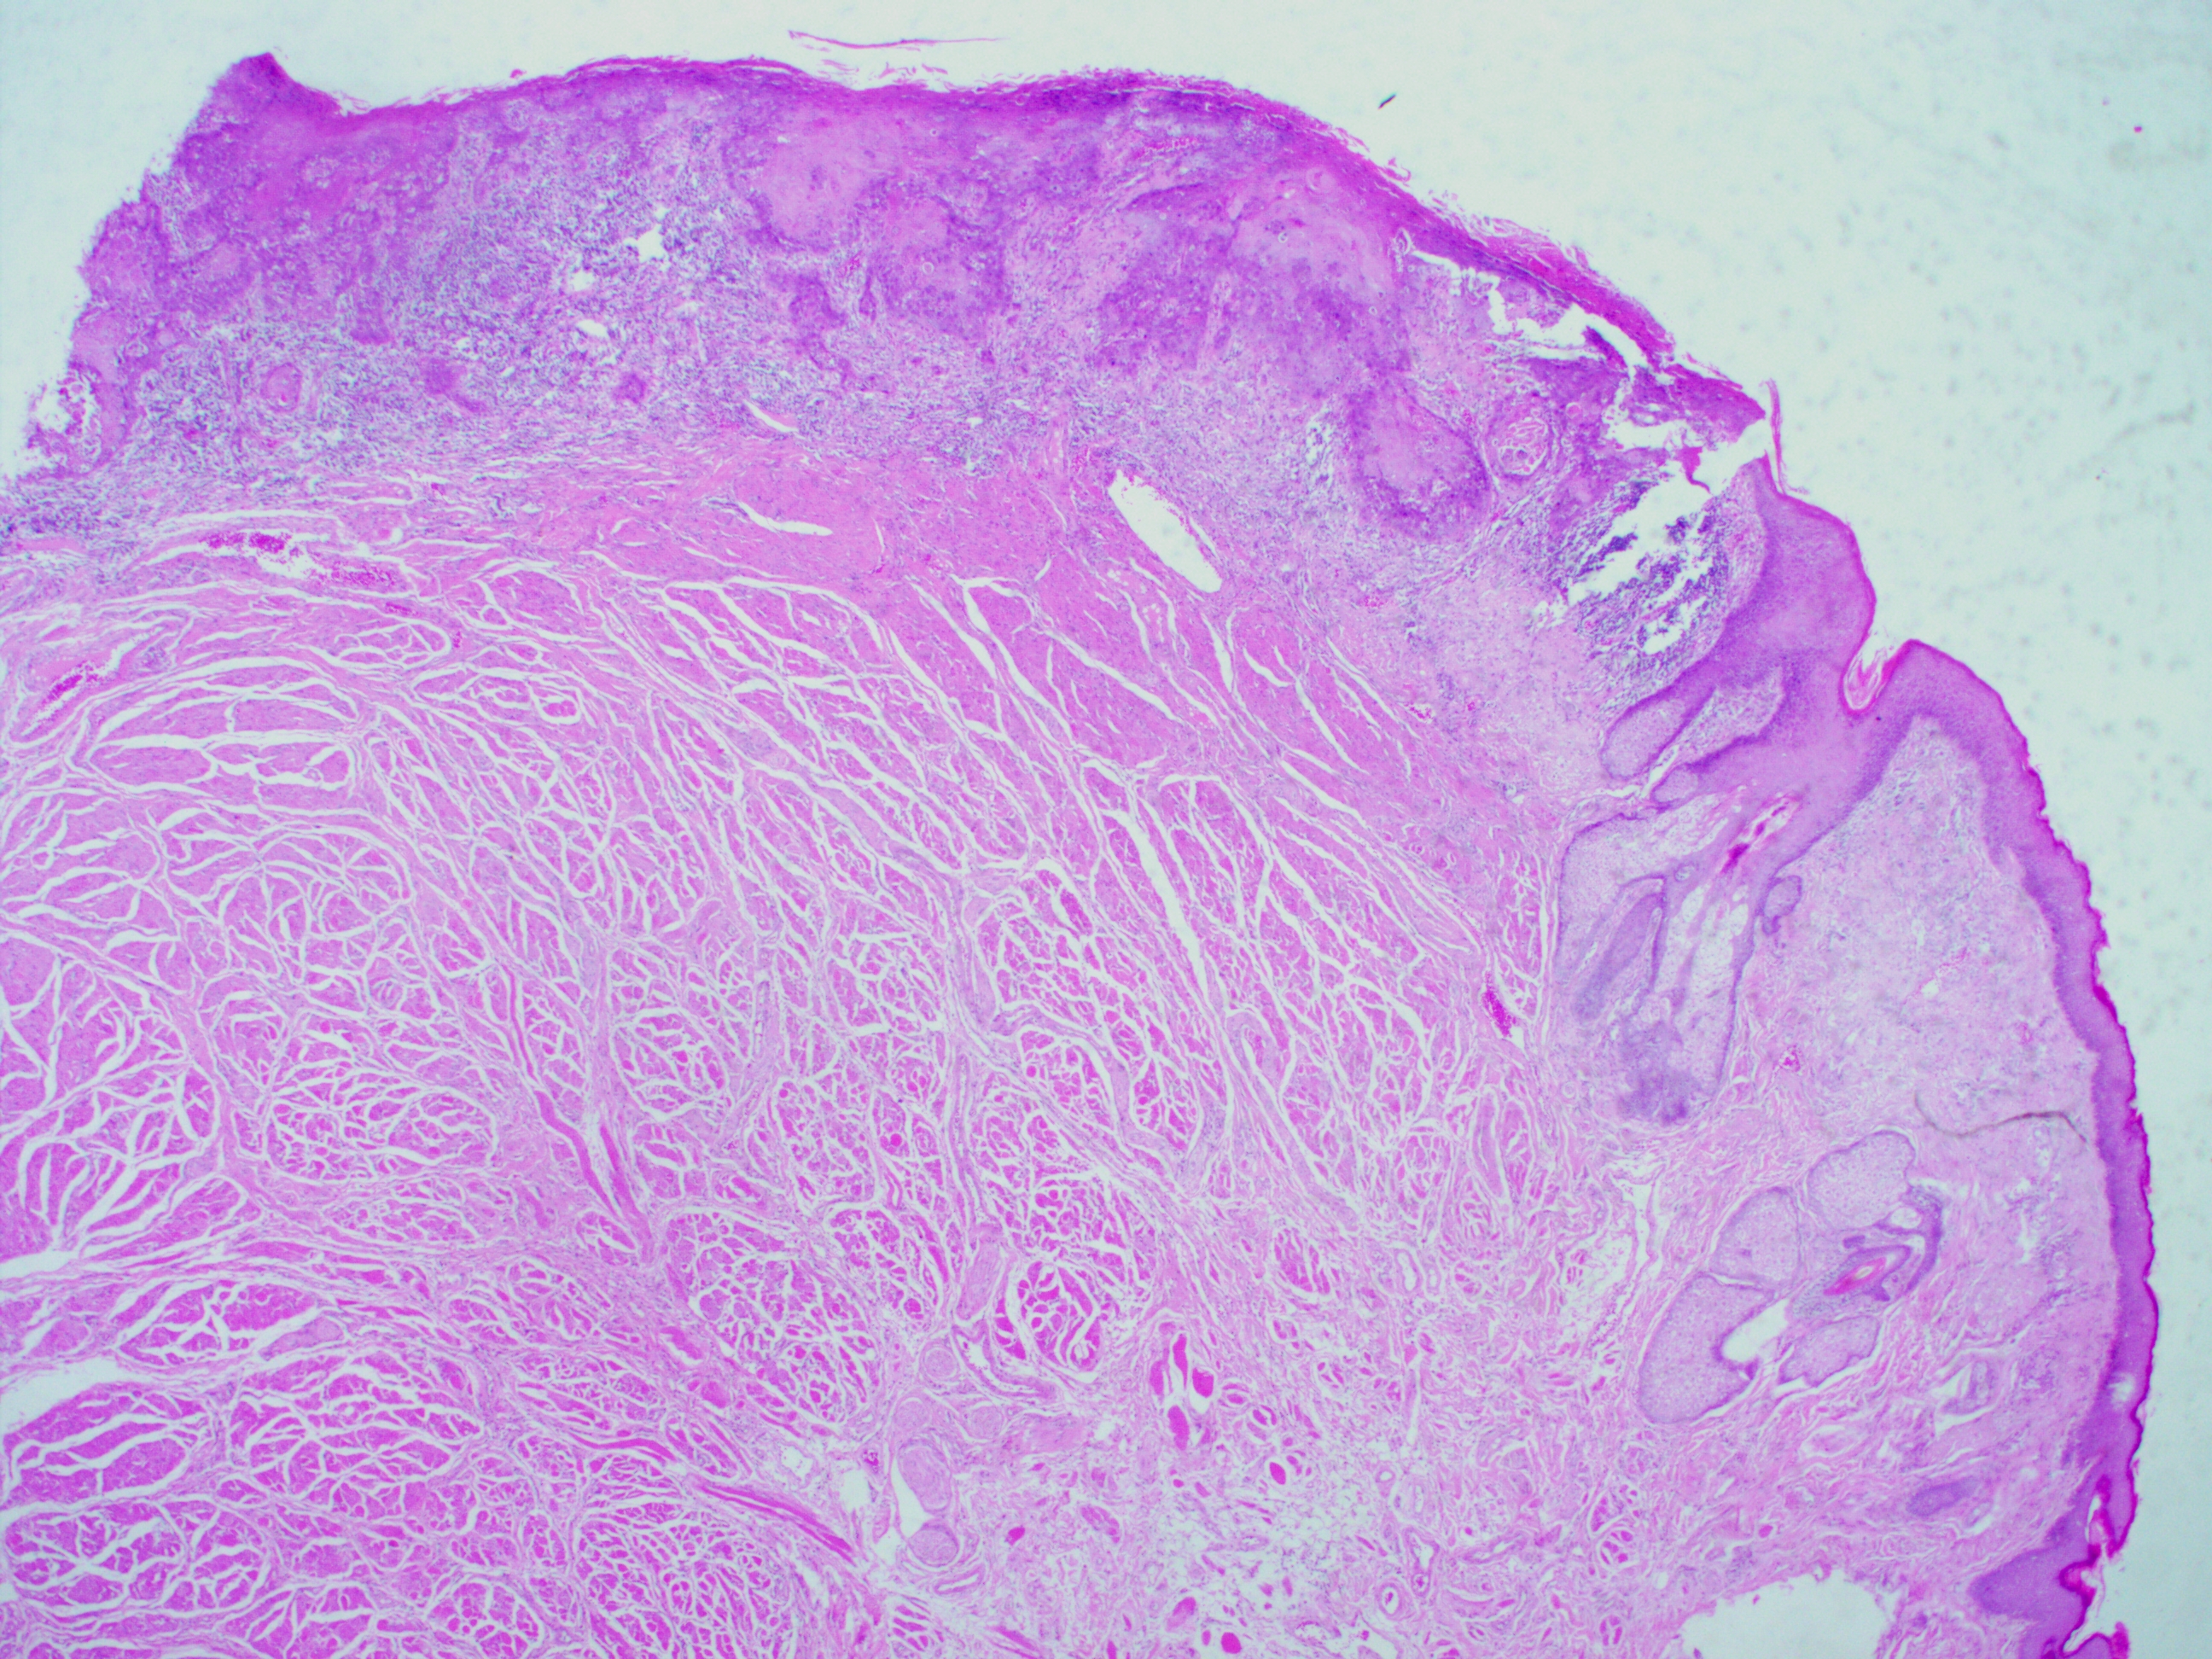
Above: total magnification 20×.
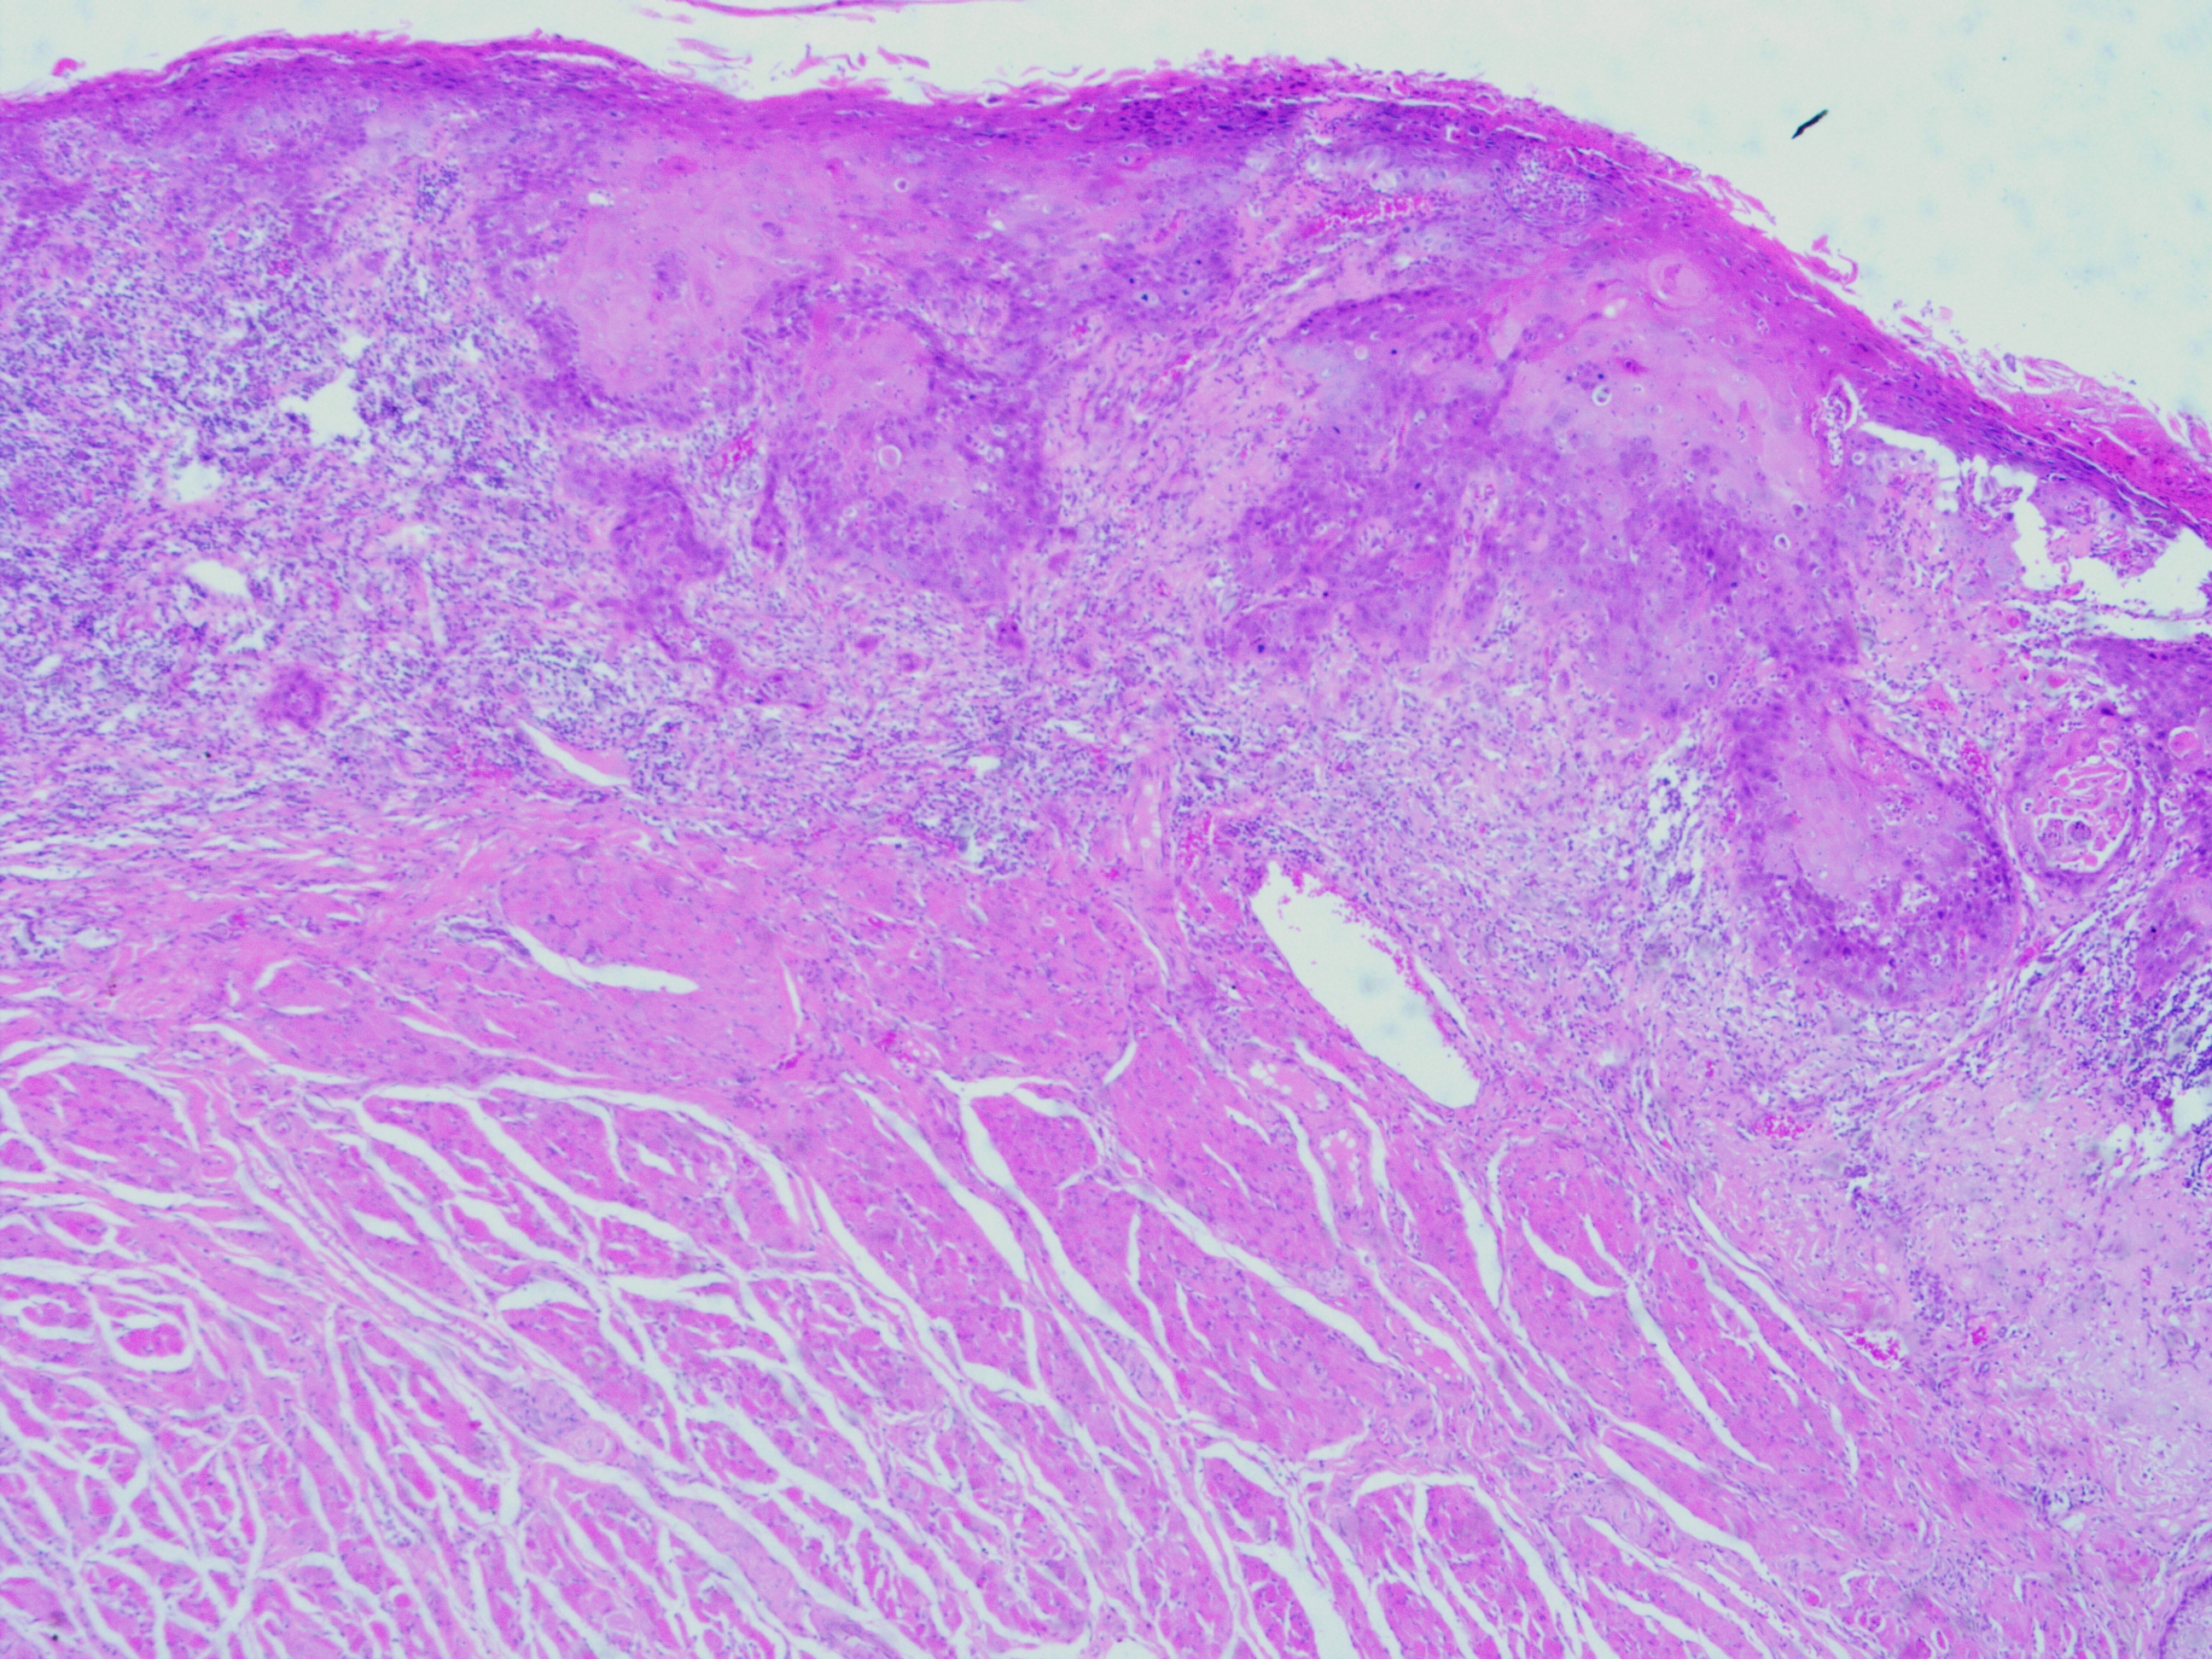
Above: total magnification 40×.
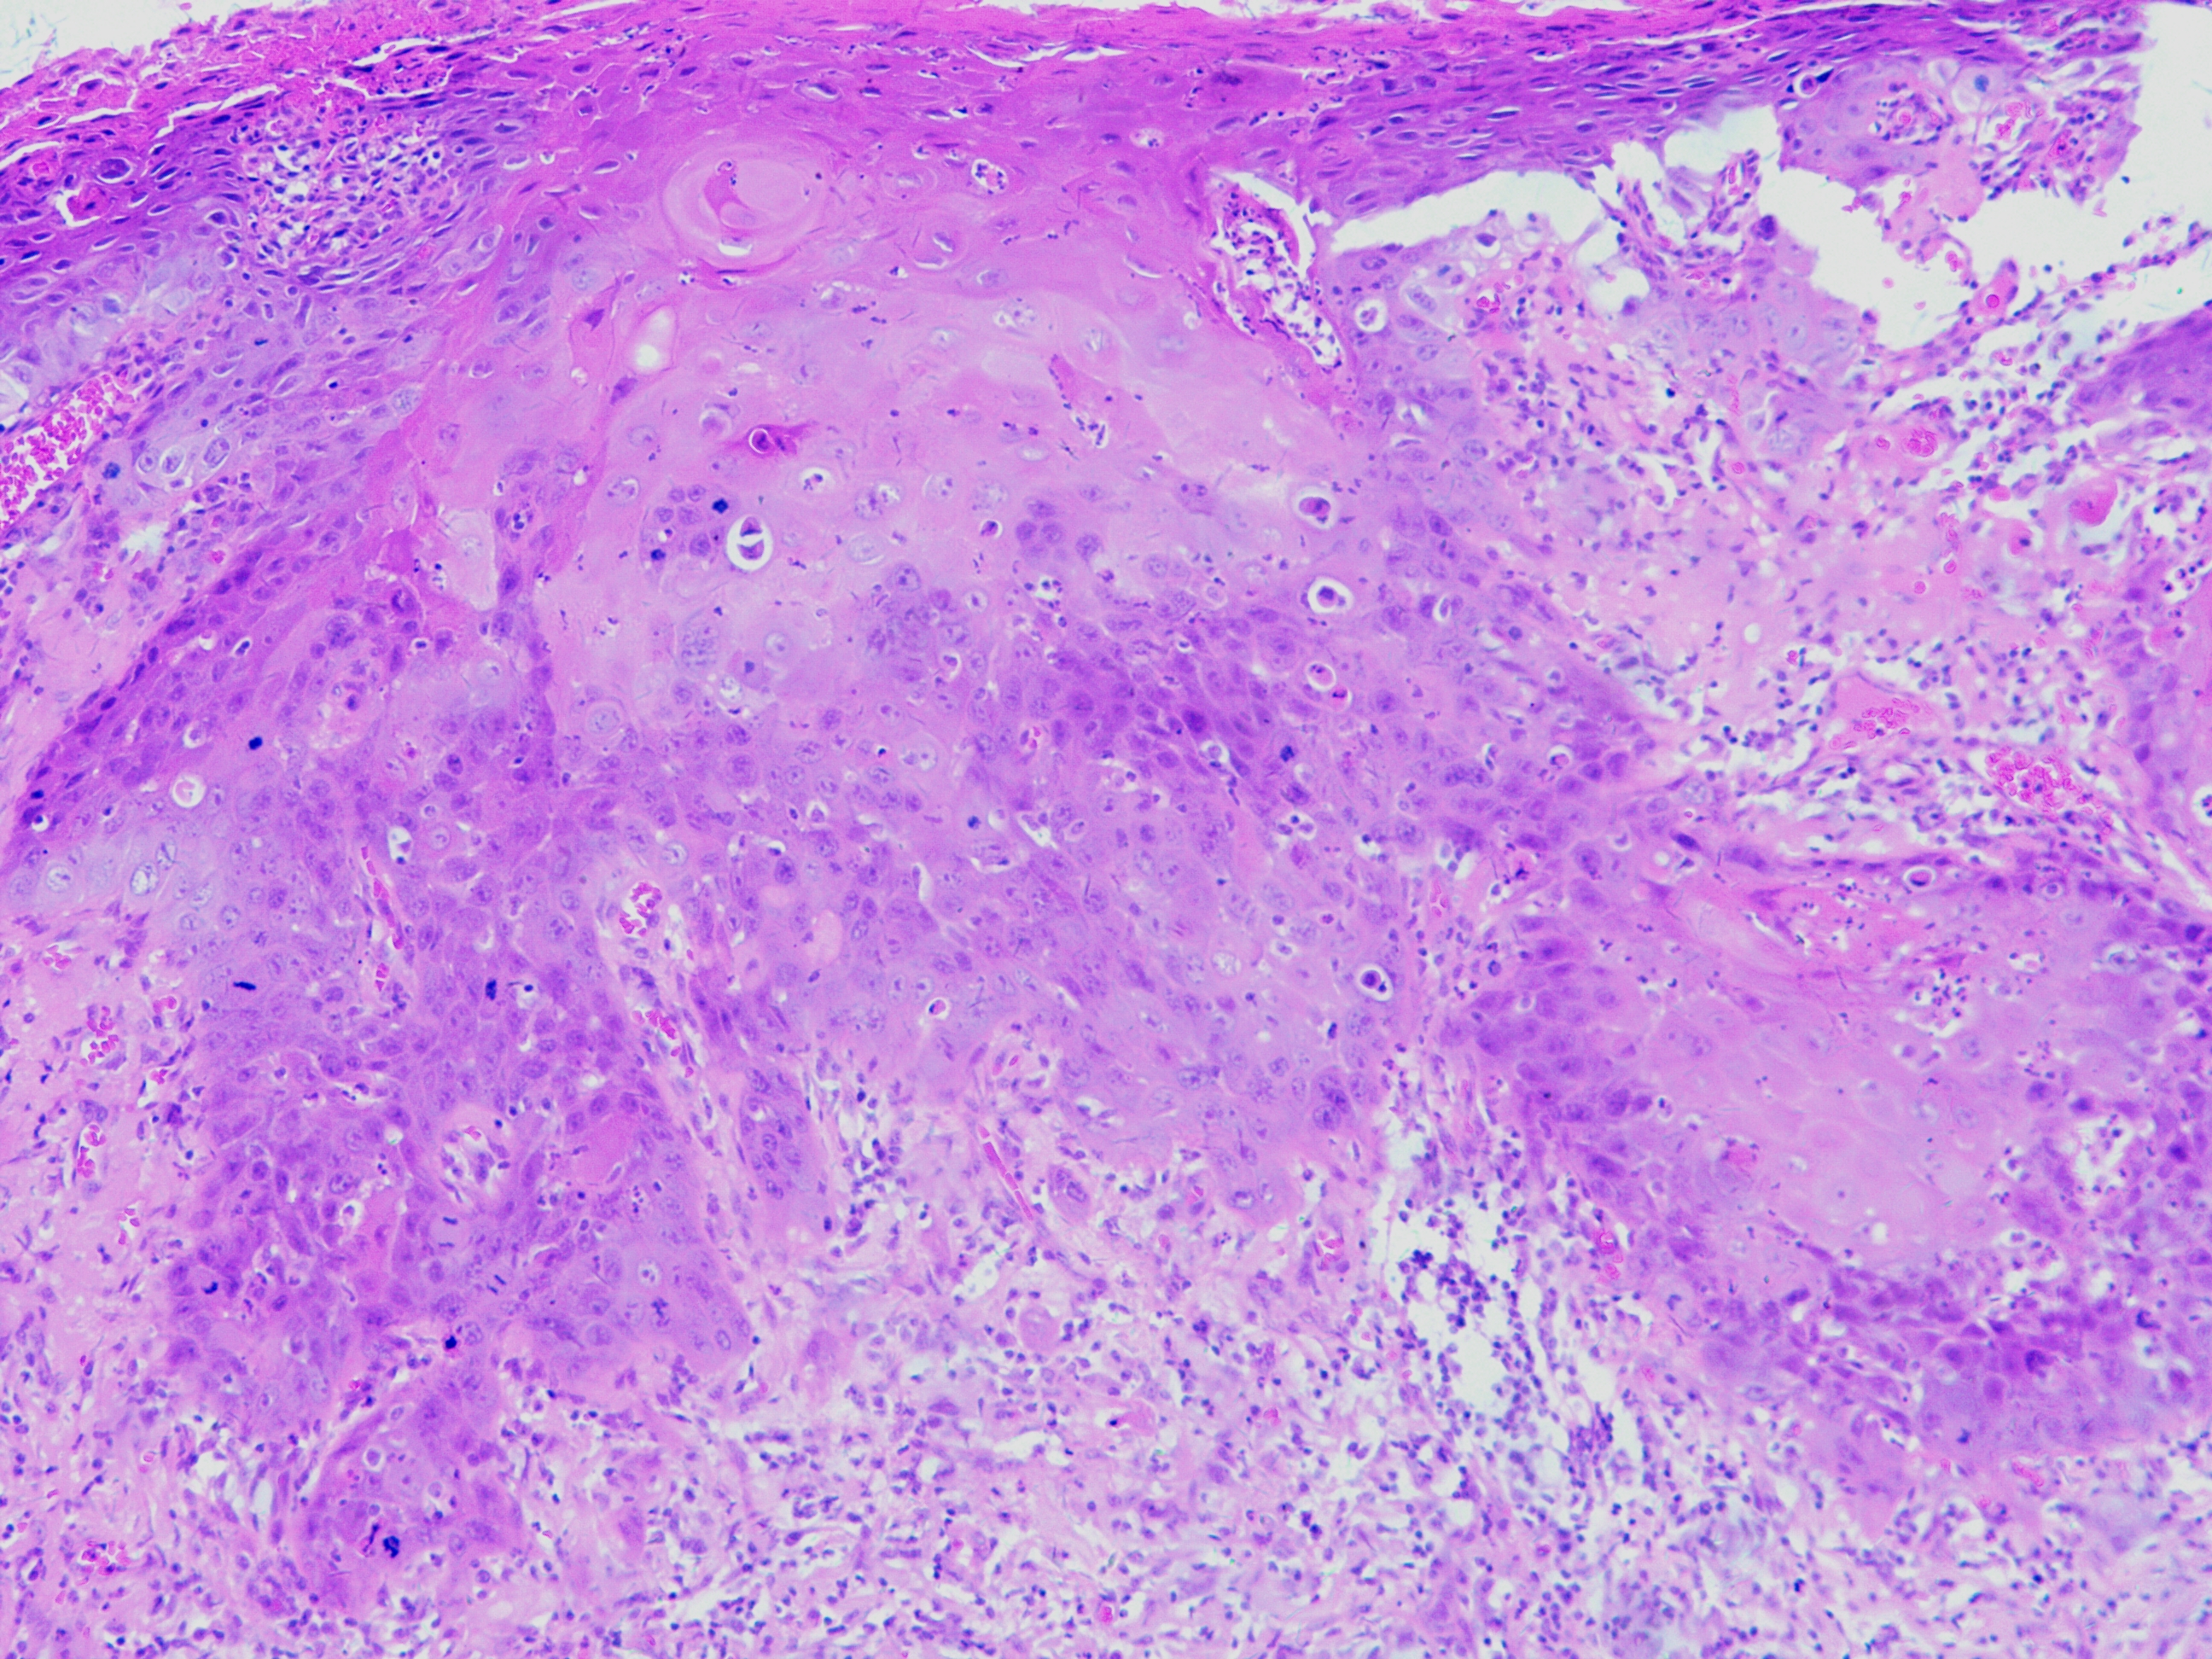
Above: total magnification 100×.
Histology of a lesion of the inner cheek (H&E). The pathologist photographed the lesion.
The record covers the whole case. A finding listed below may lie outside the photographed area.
Pathology gave a diagnosis of moderately differentiated squamous cell carcinoma (G2). The record shows no perineural invasion (PNI), vascular invasion or lymph node metastasis. The resection margin was recorded as clear of tumor.